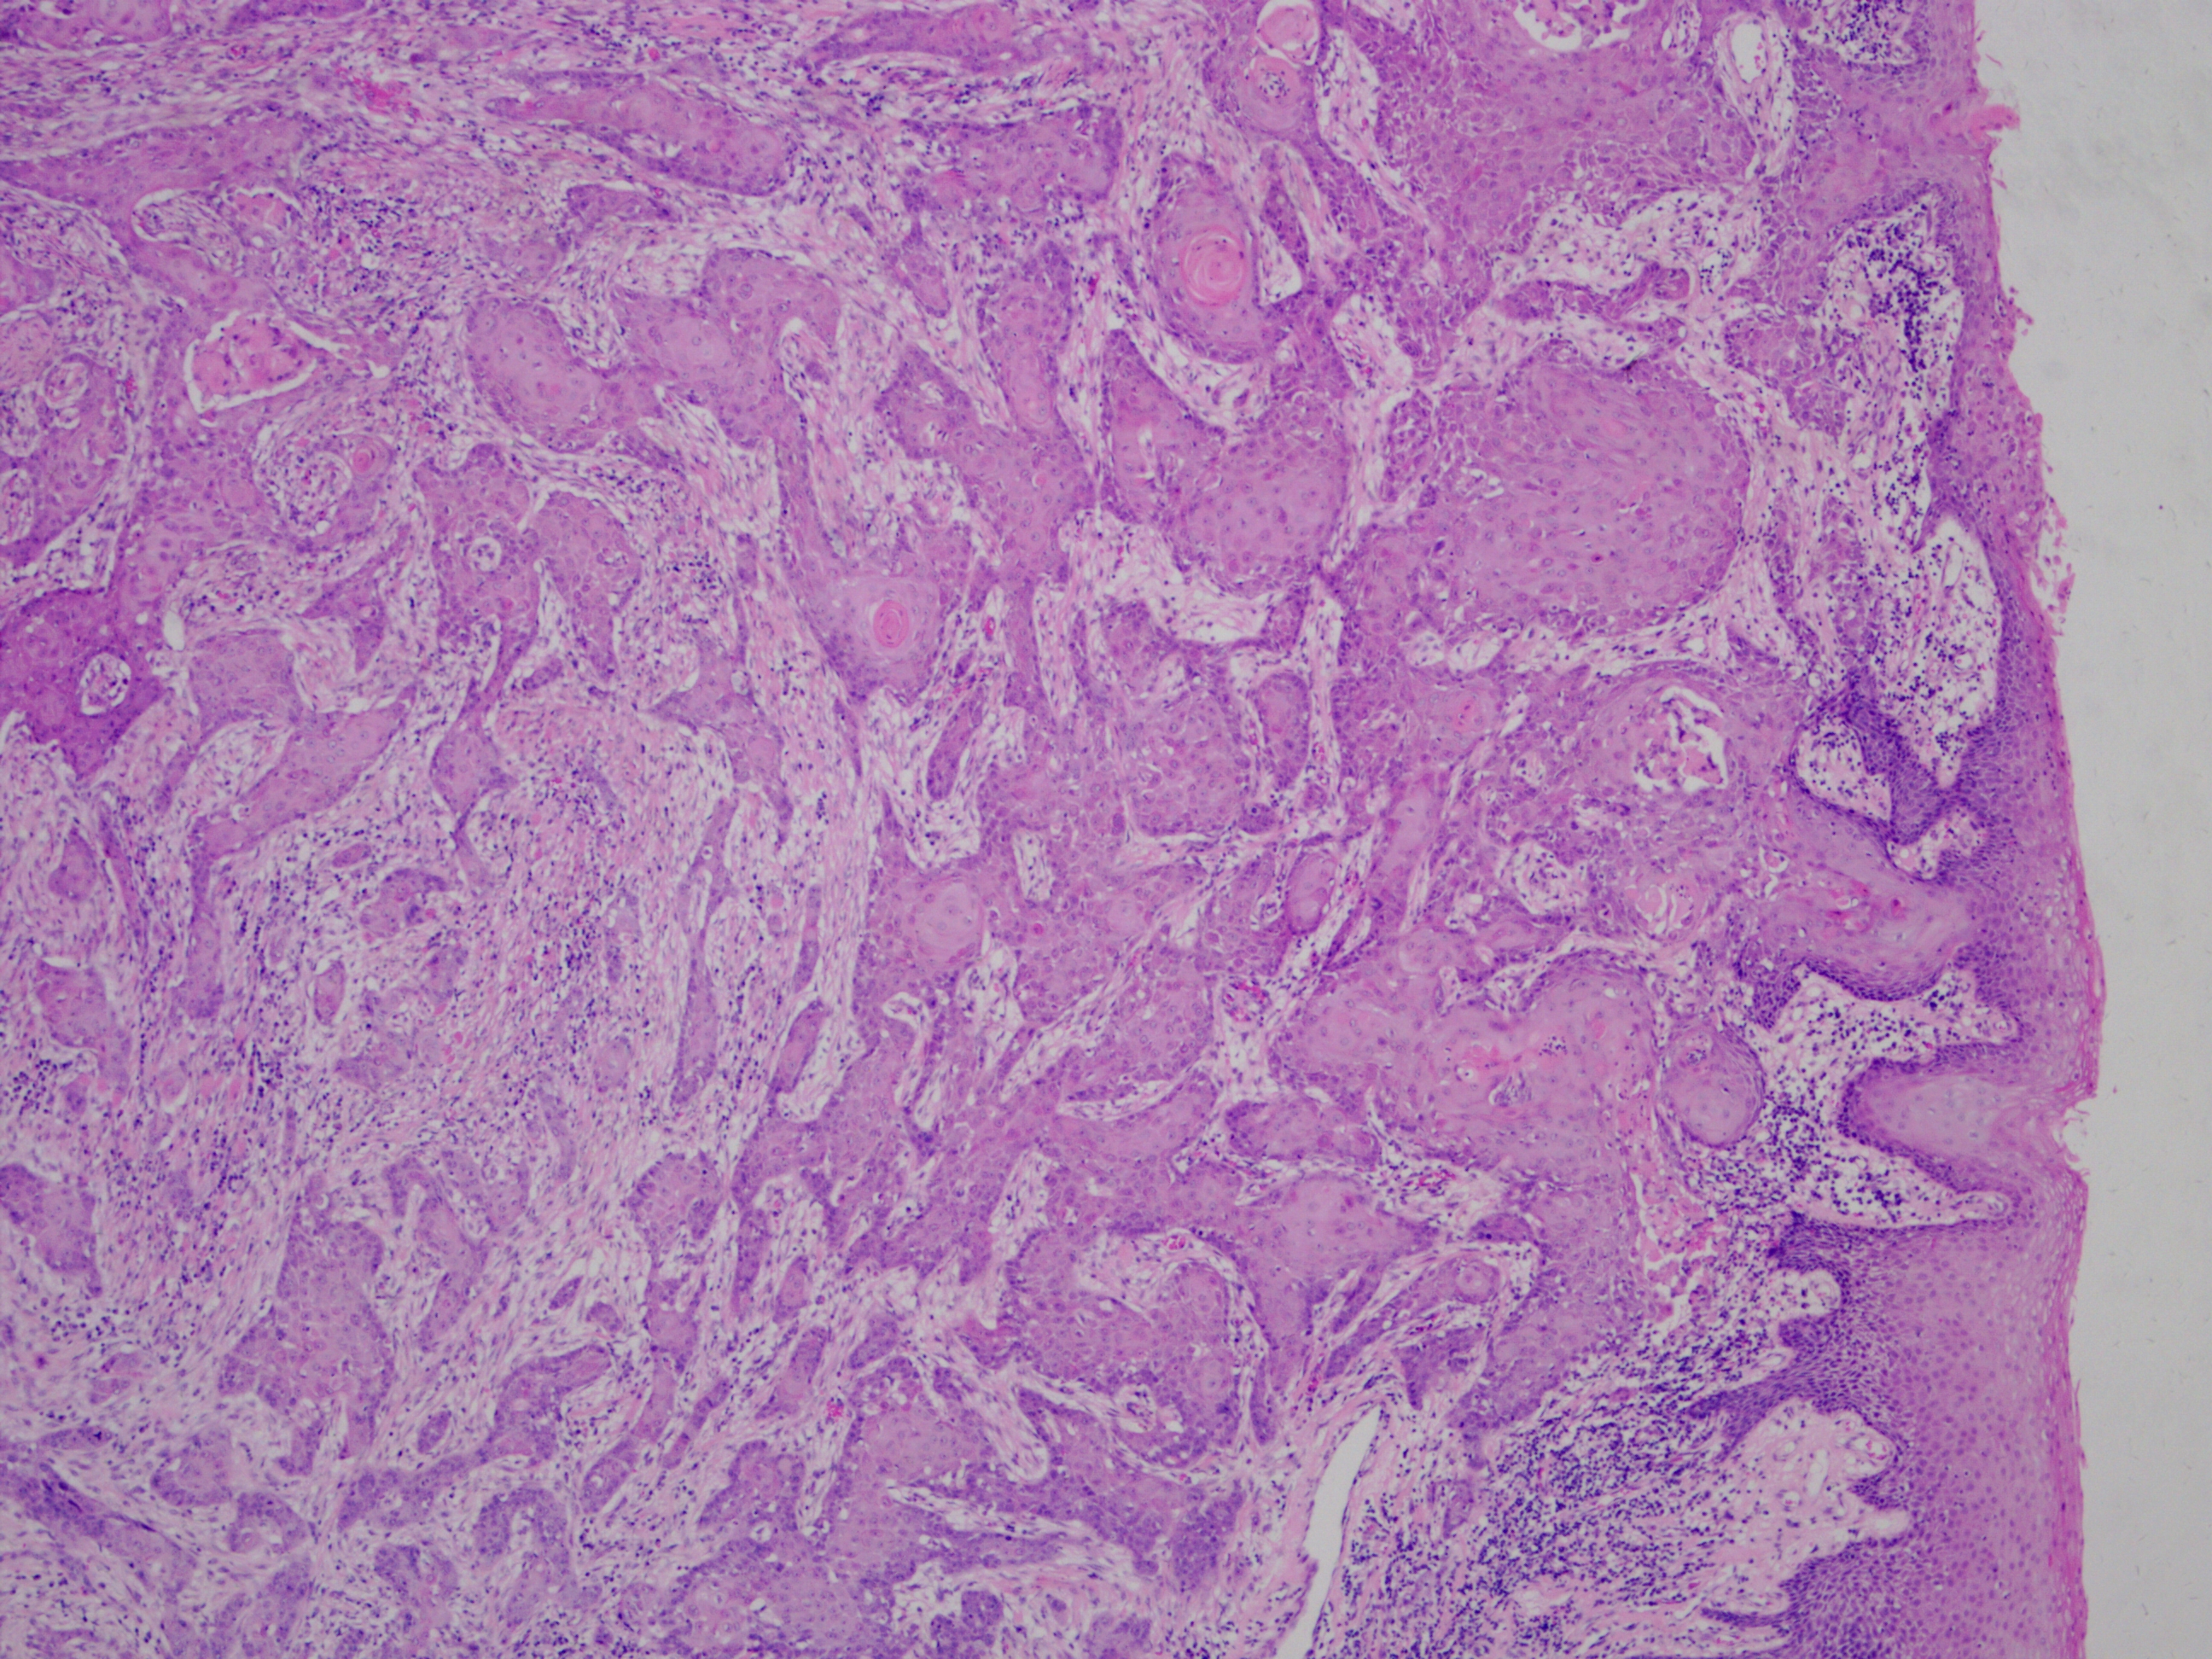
Above: total magnification 40×.
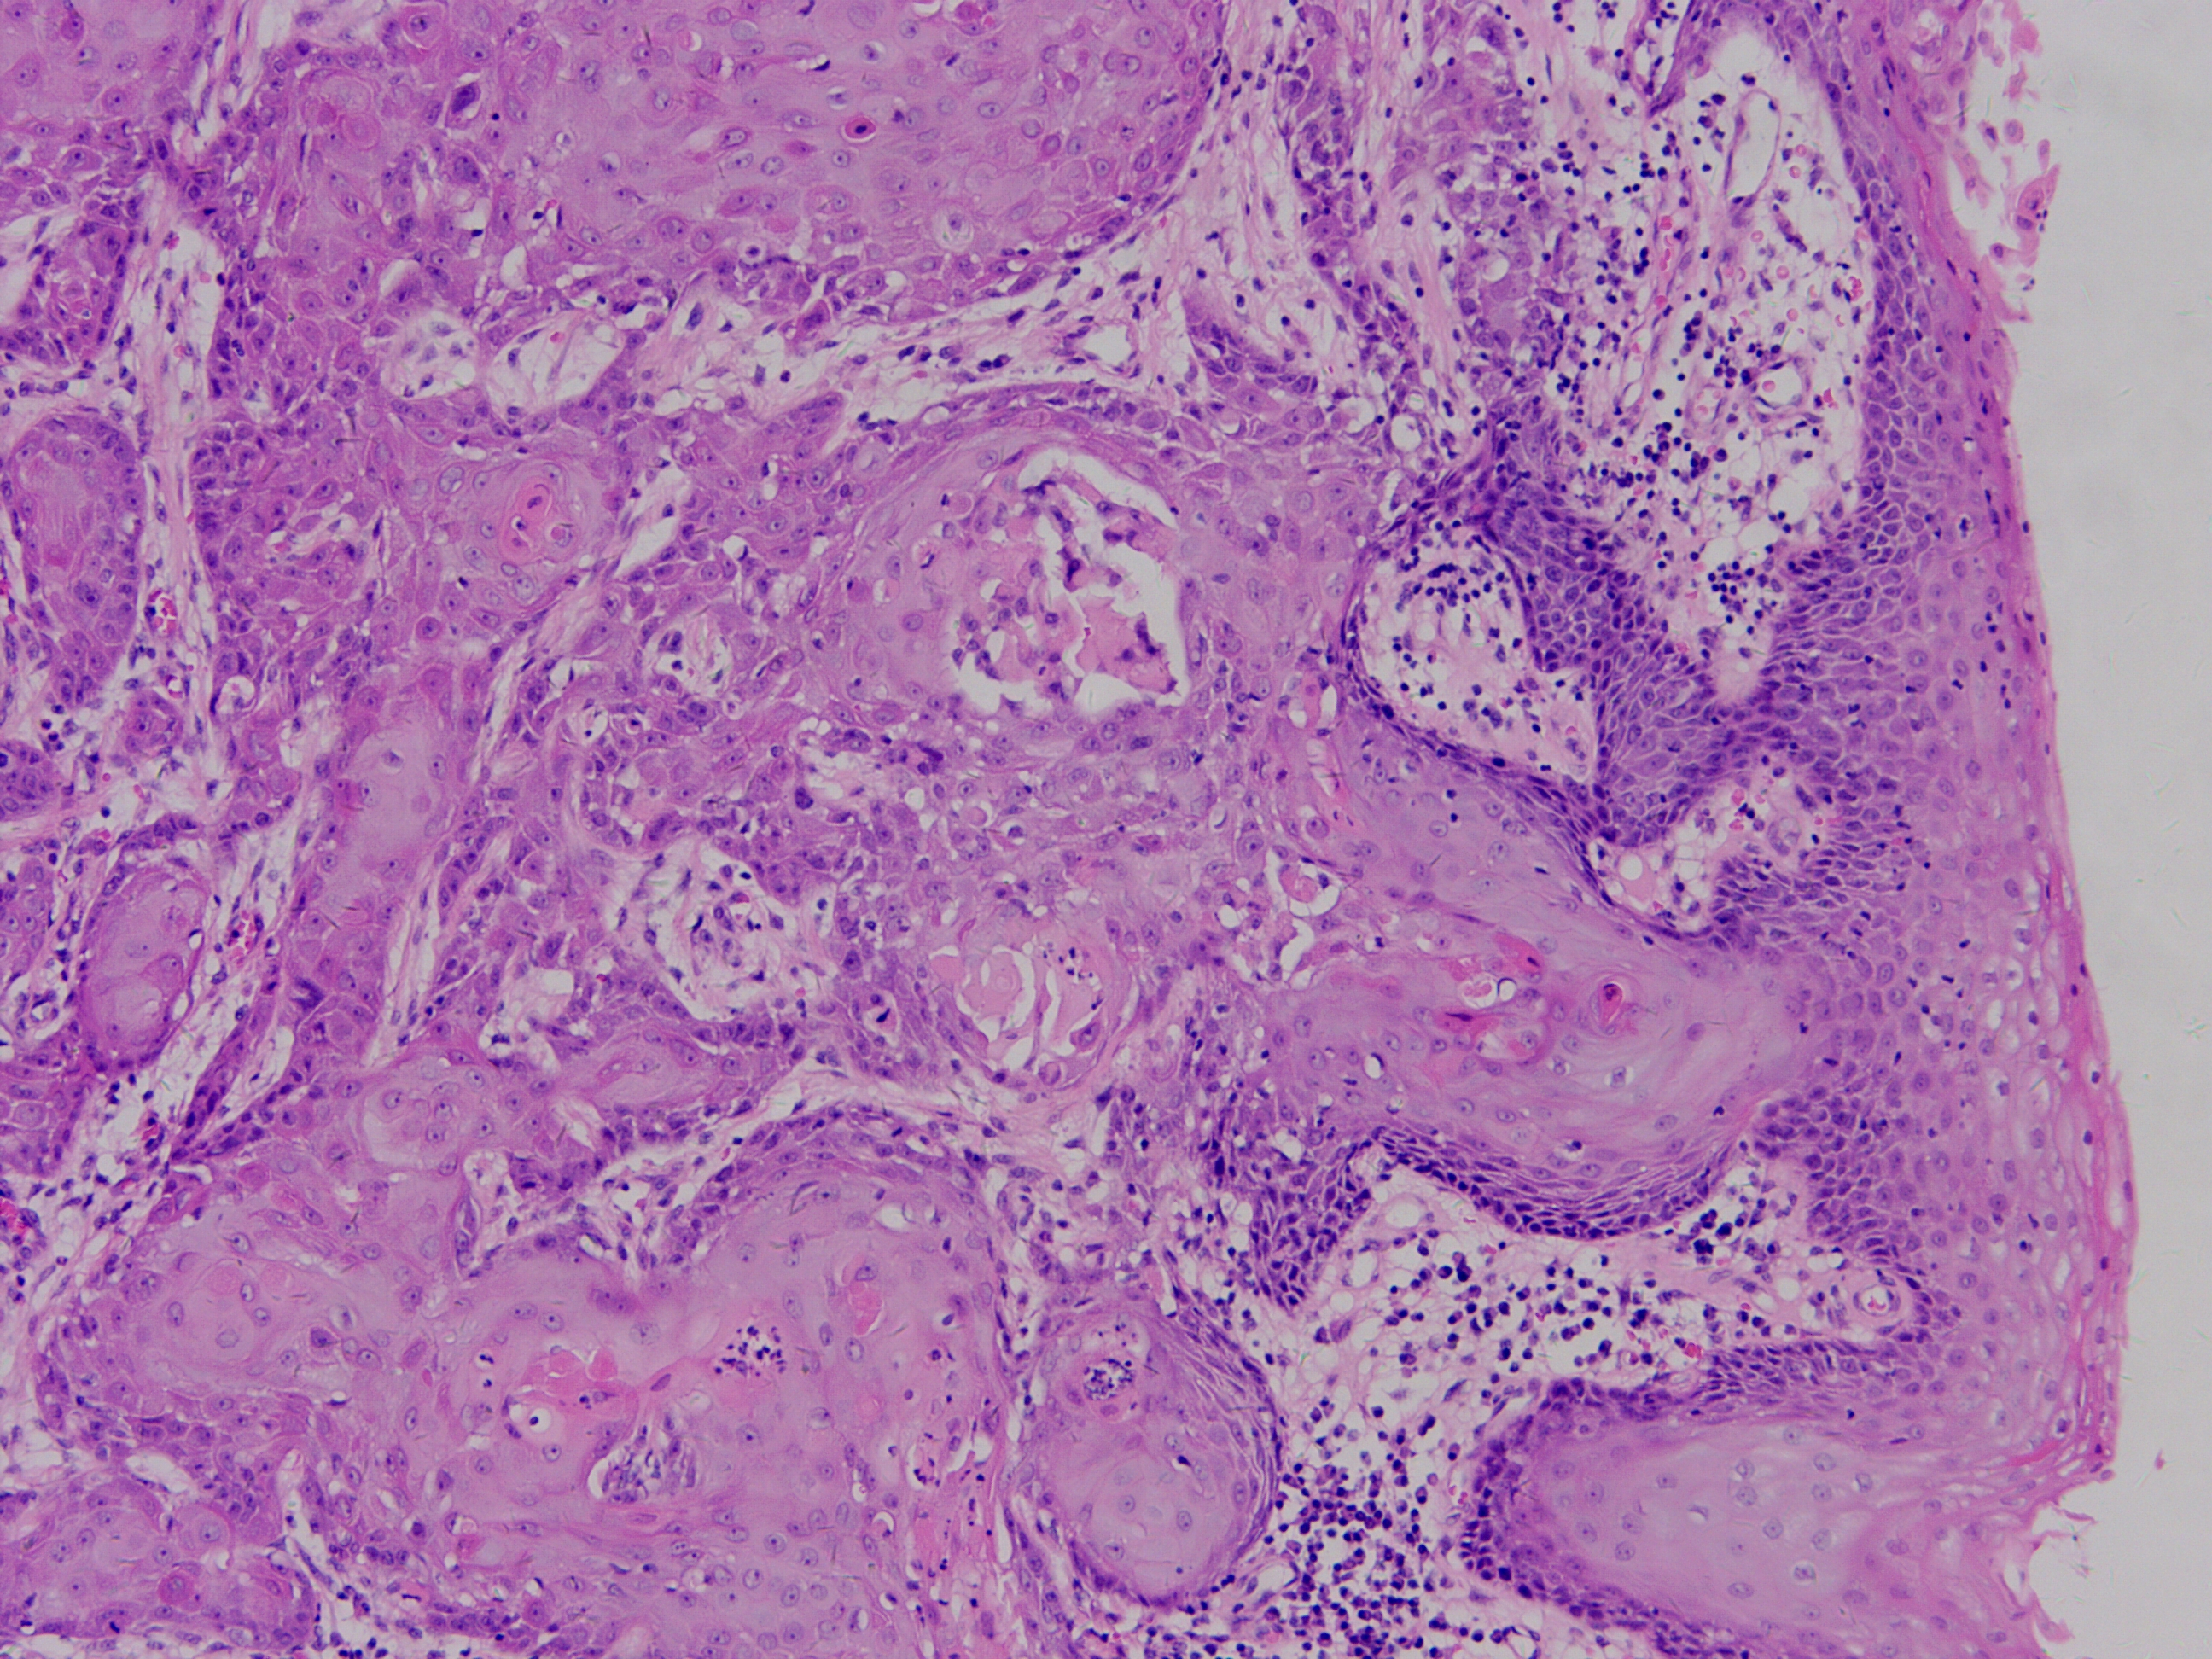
Above: total magnification 100×.
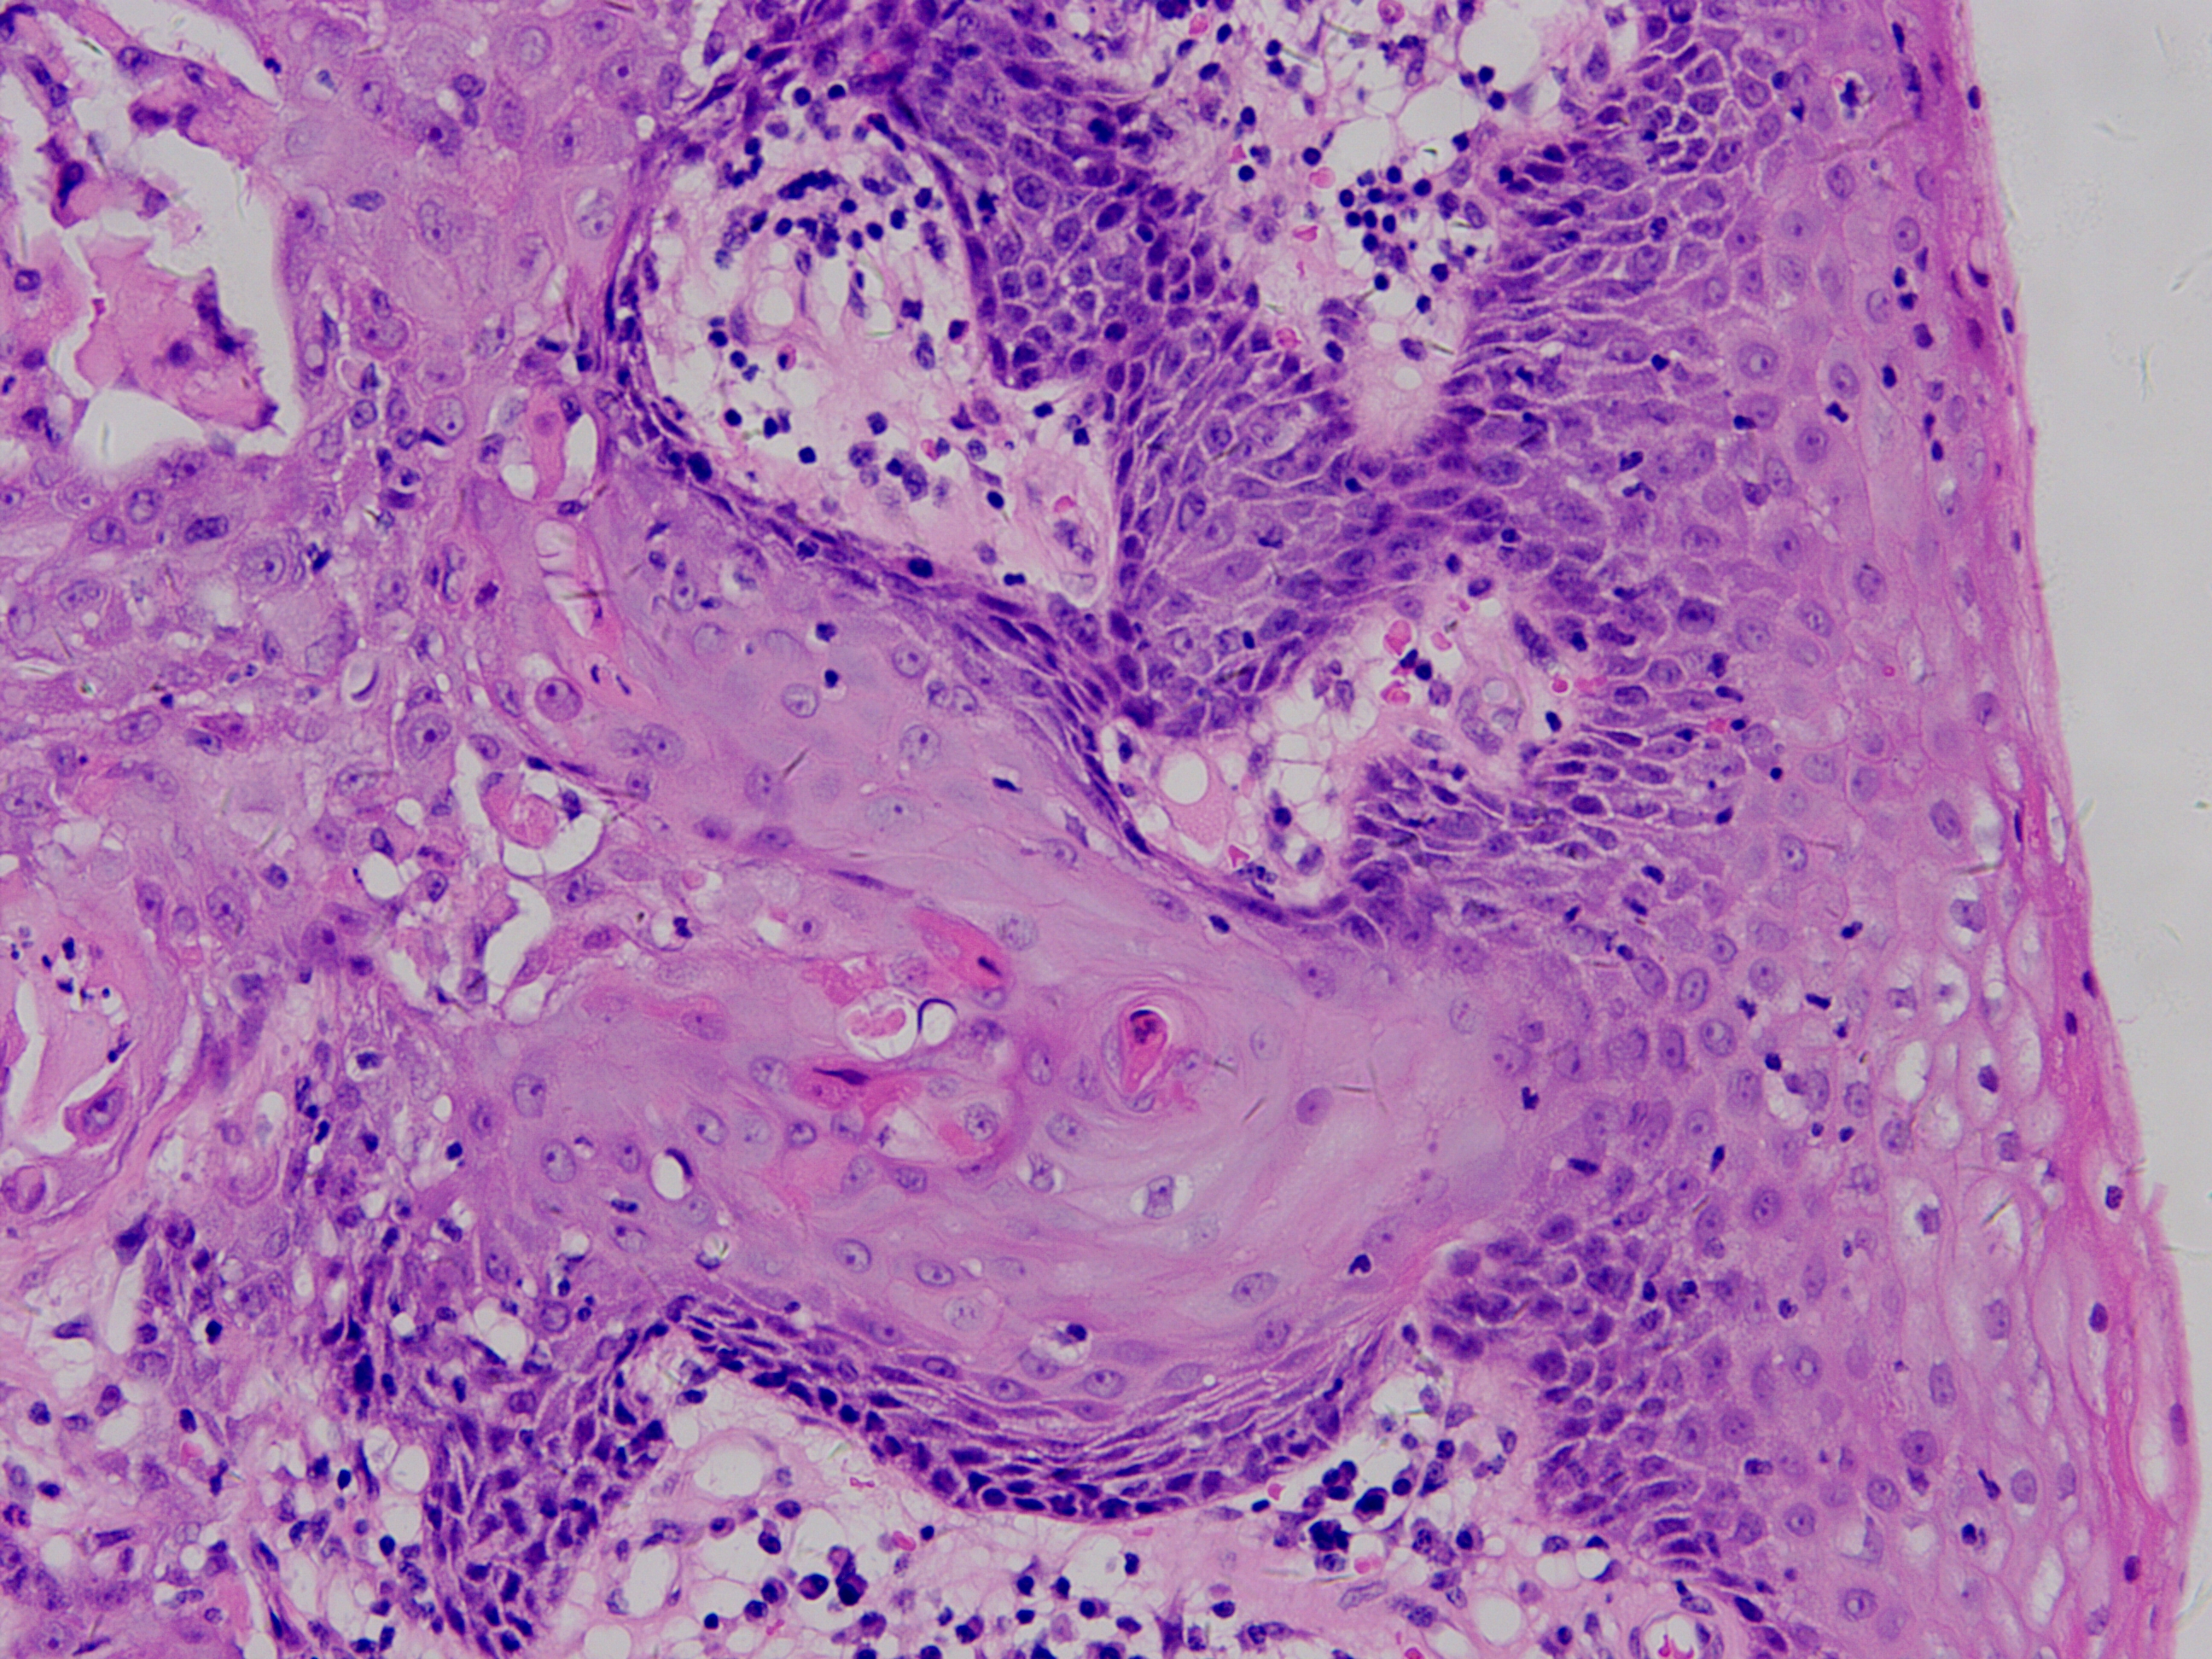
Above: total magnification 200×.
Light microscopy, hematoxylin and eosin stain, tissue from the tongue. In view is the tumor.
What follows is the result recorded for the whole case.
The diagnosis is squamous cell carcinoma (SCC), moderately differentiated.